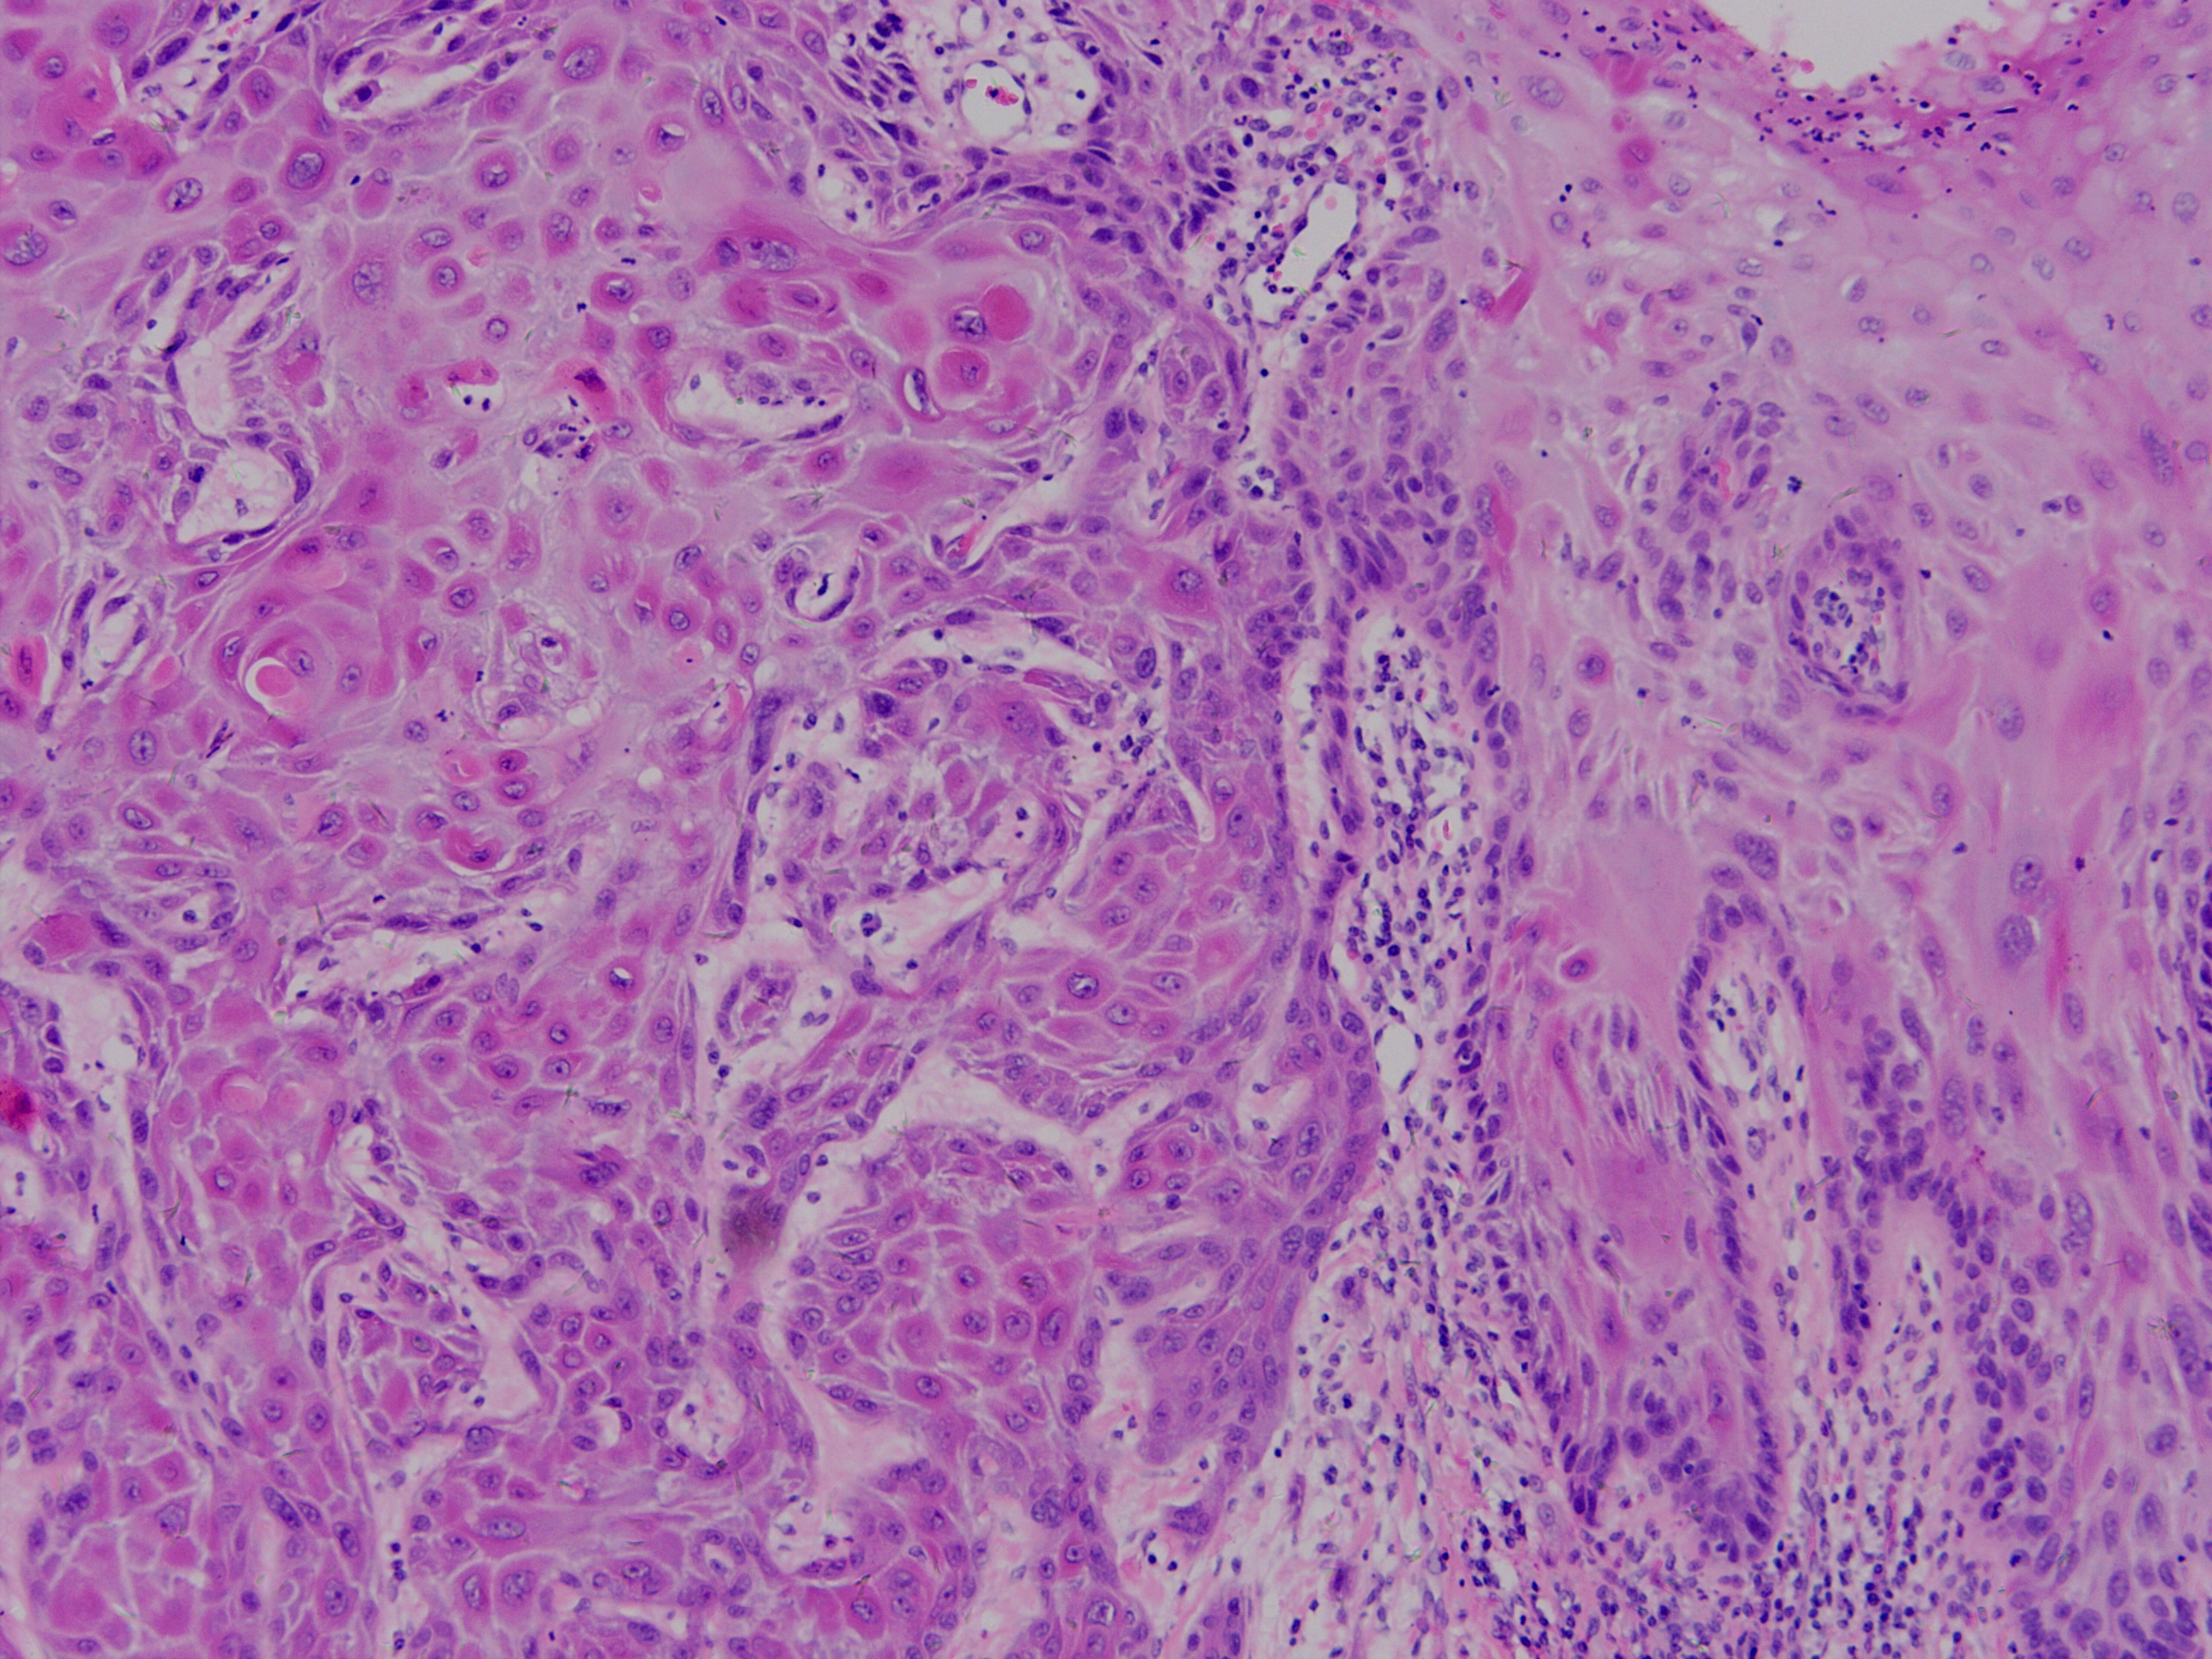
Figure 1. H&E, original magnification ×100.
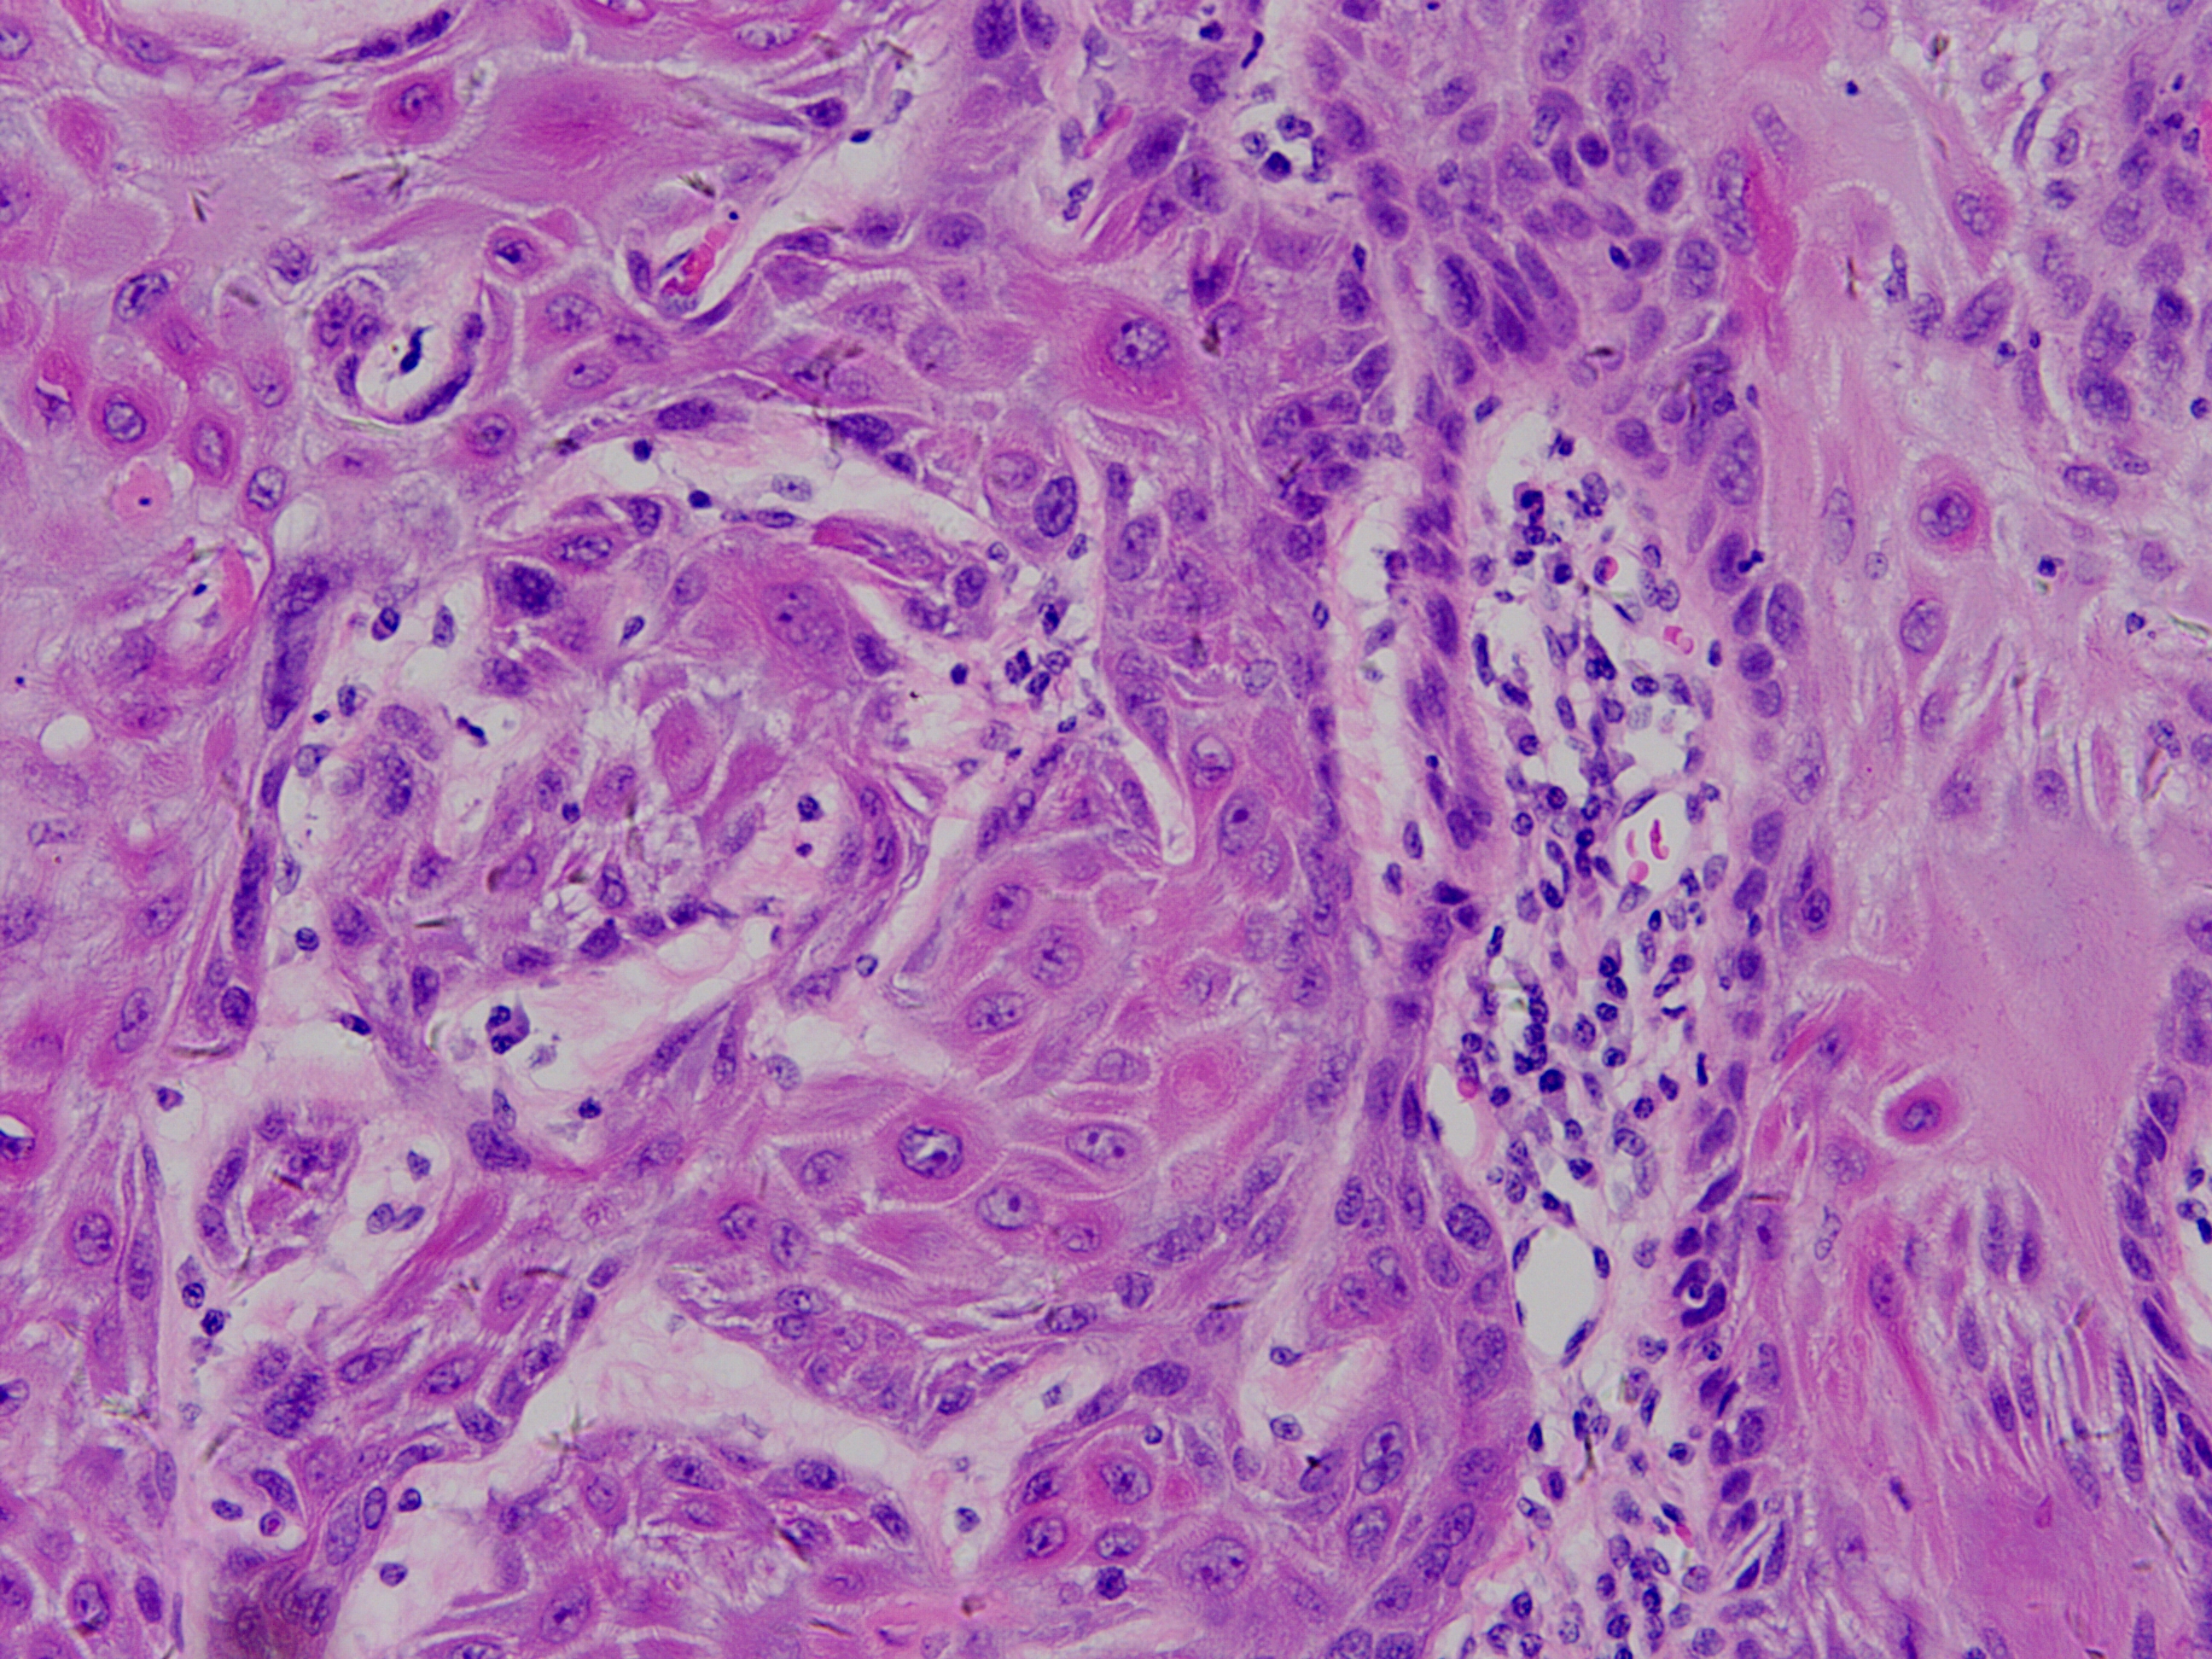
Figure 2. H&E, original magnification ×200.
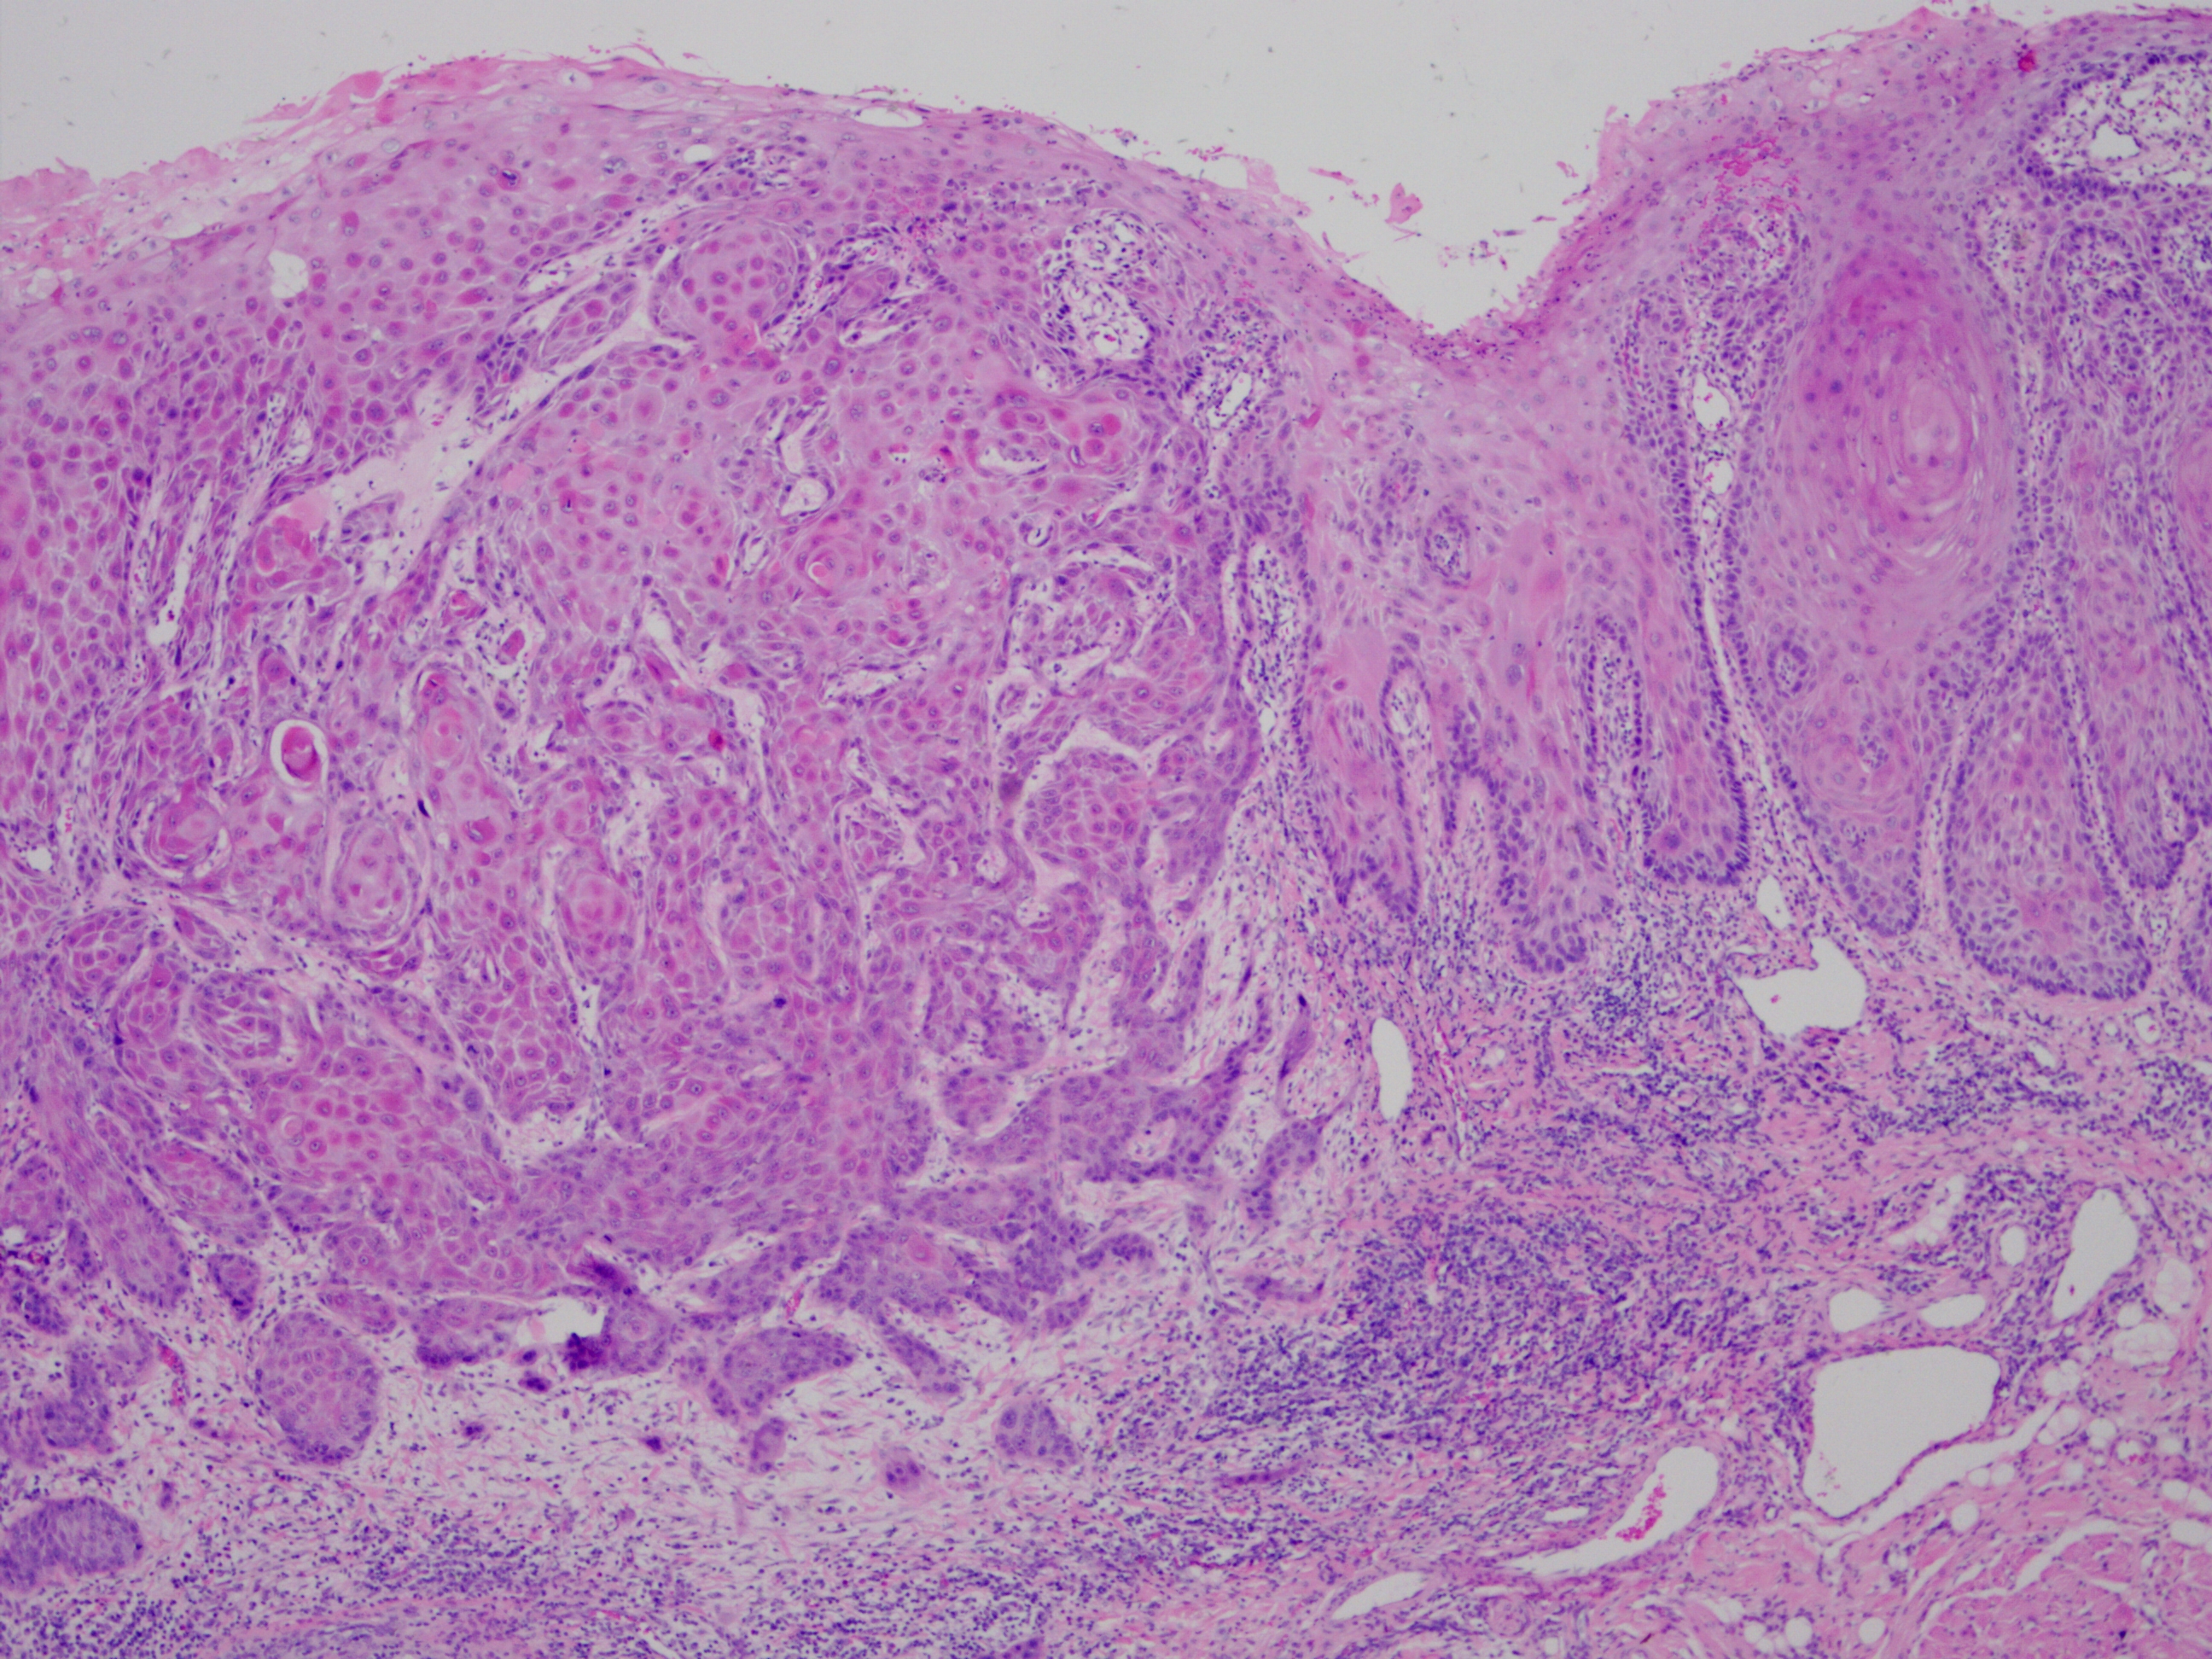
Figure 3. H&E, original magnification ×40.
Paraffin section from the tongue, H&E: three microscope photos from the tumor.
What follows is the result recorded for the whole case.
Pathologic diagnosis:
Squamous cell carcinoma (SCC), well differentiated.